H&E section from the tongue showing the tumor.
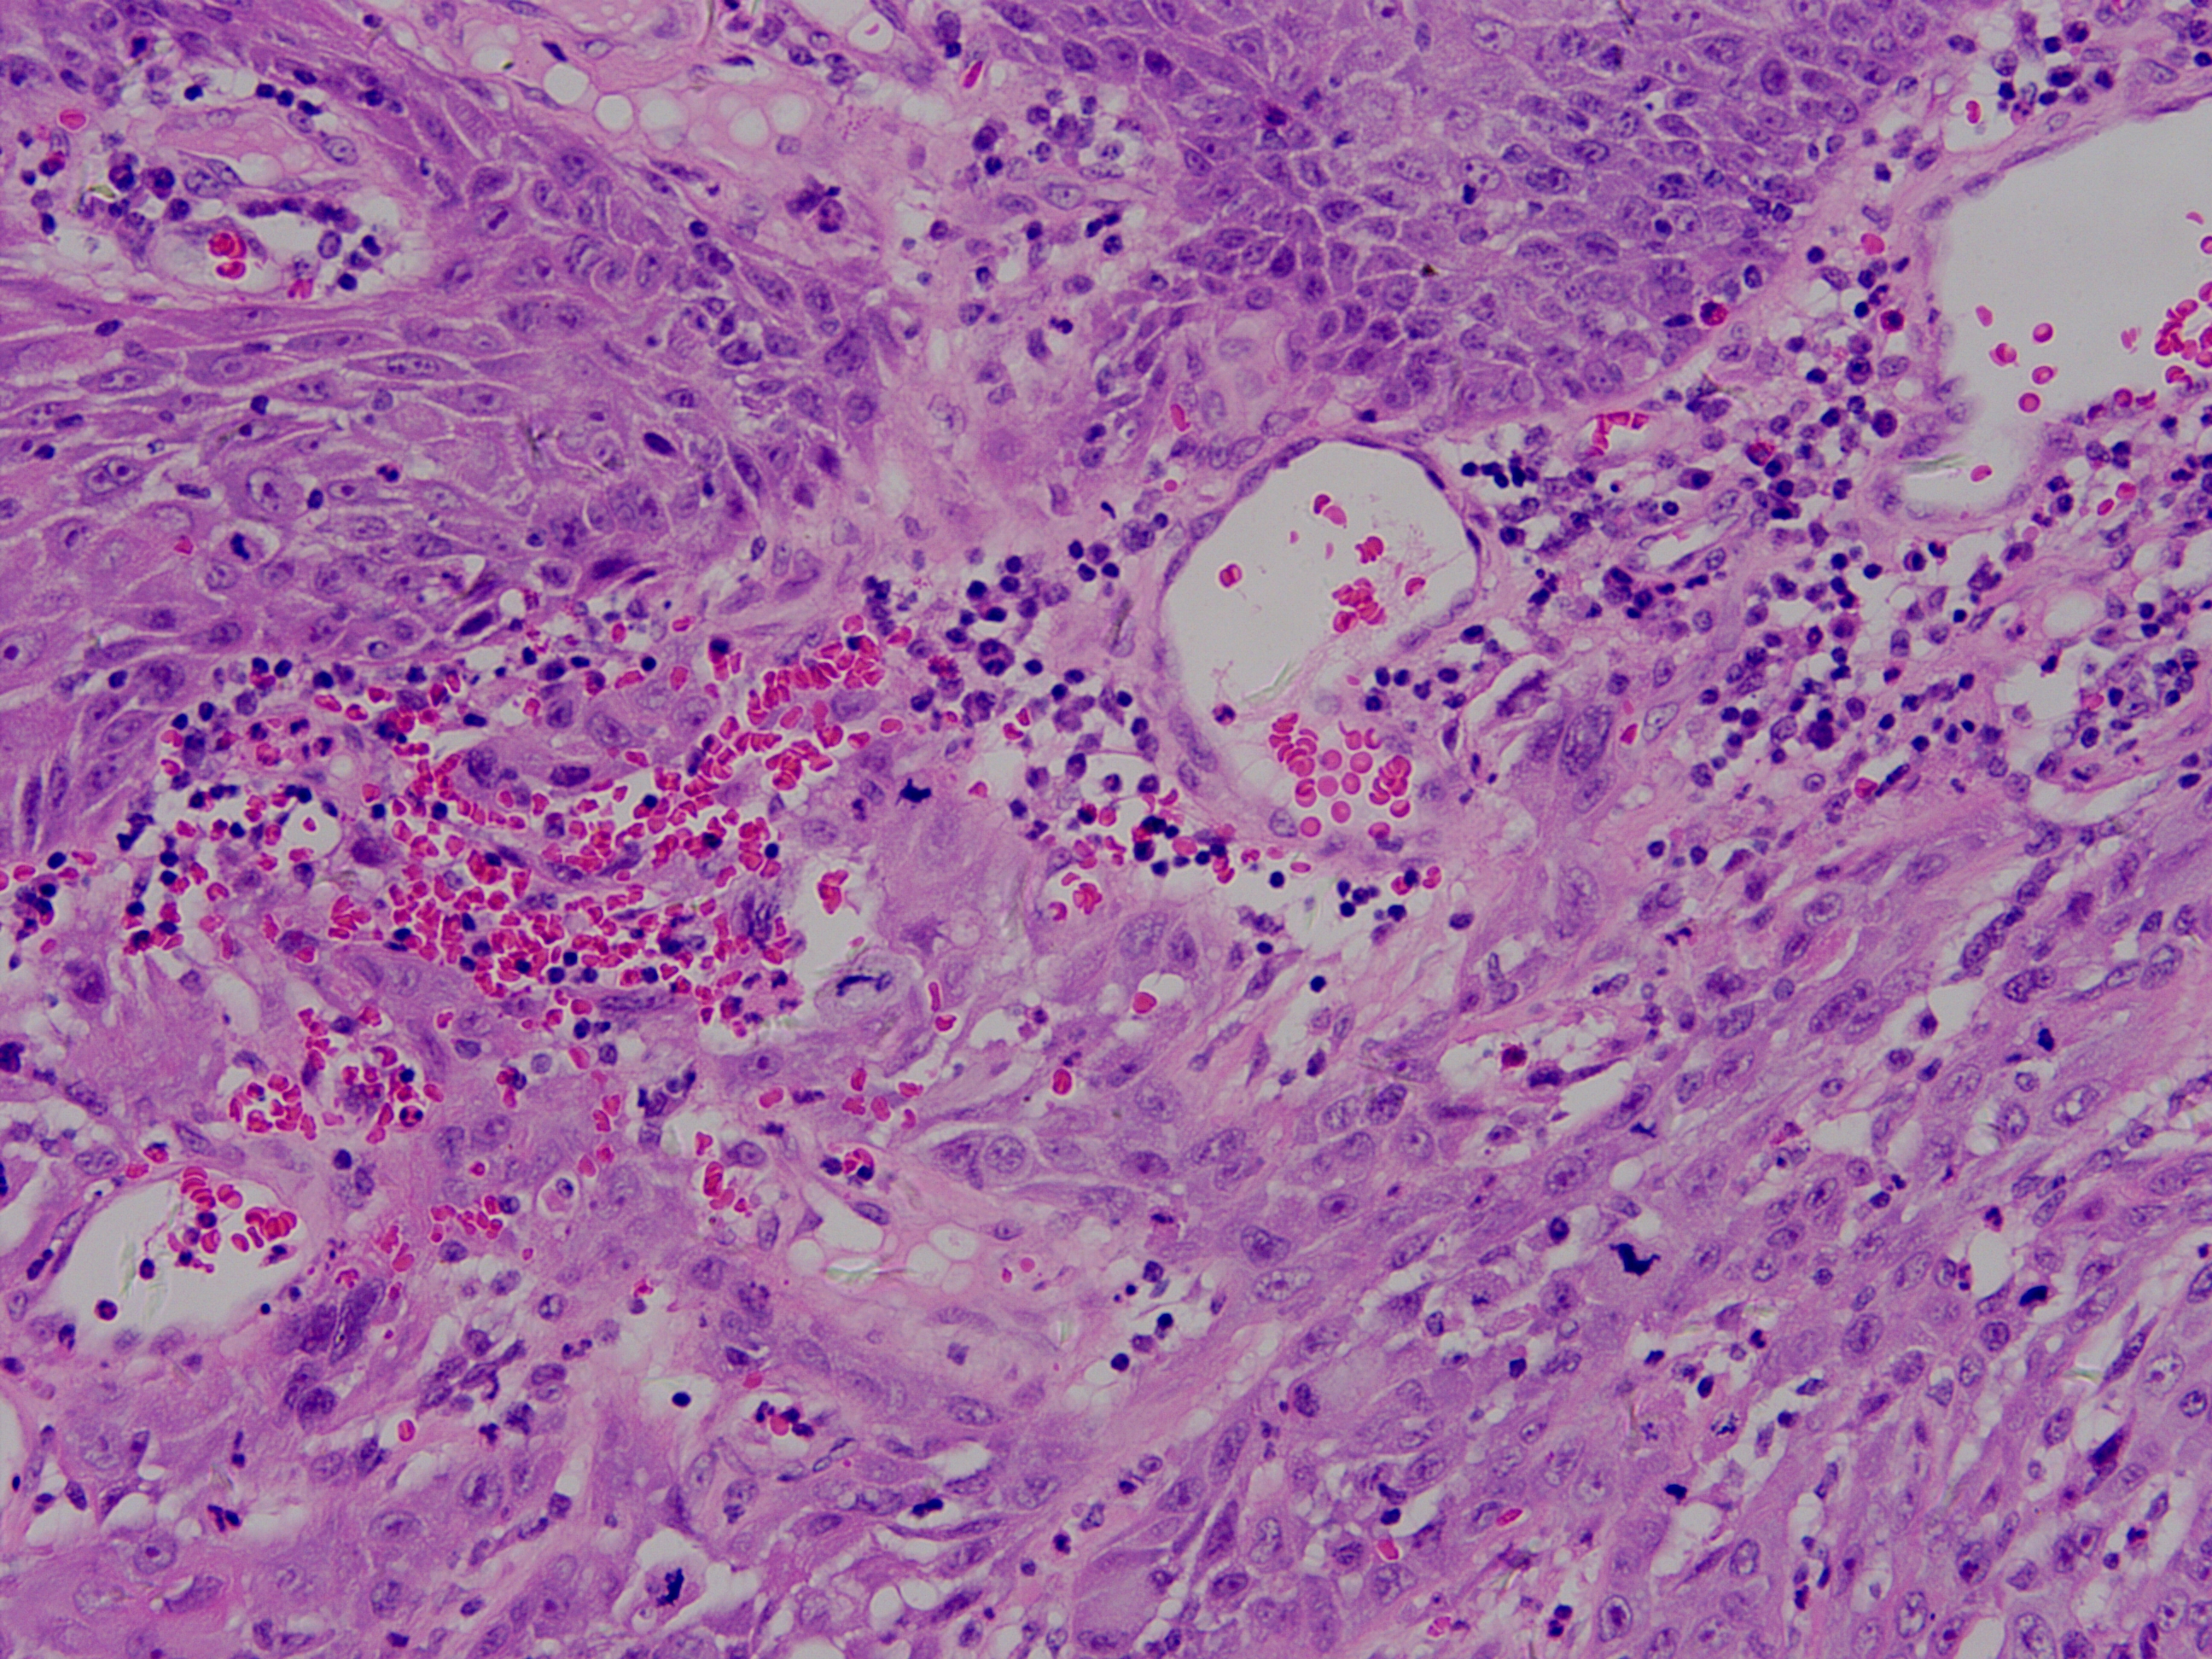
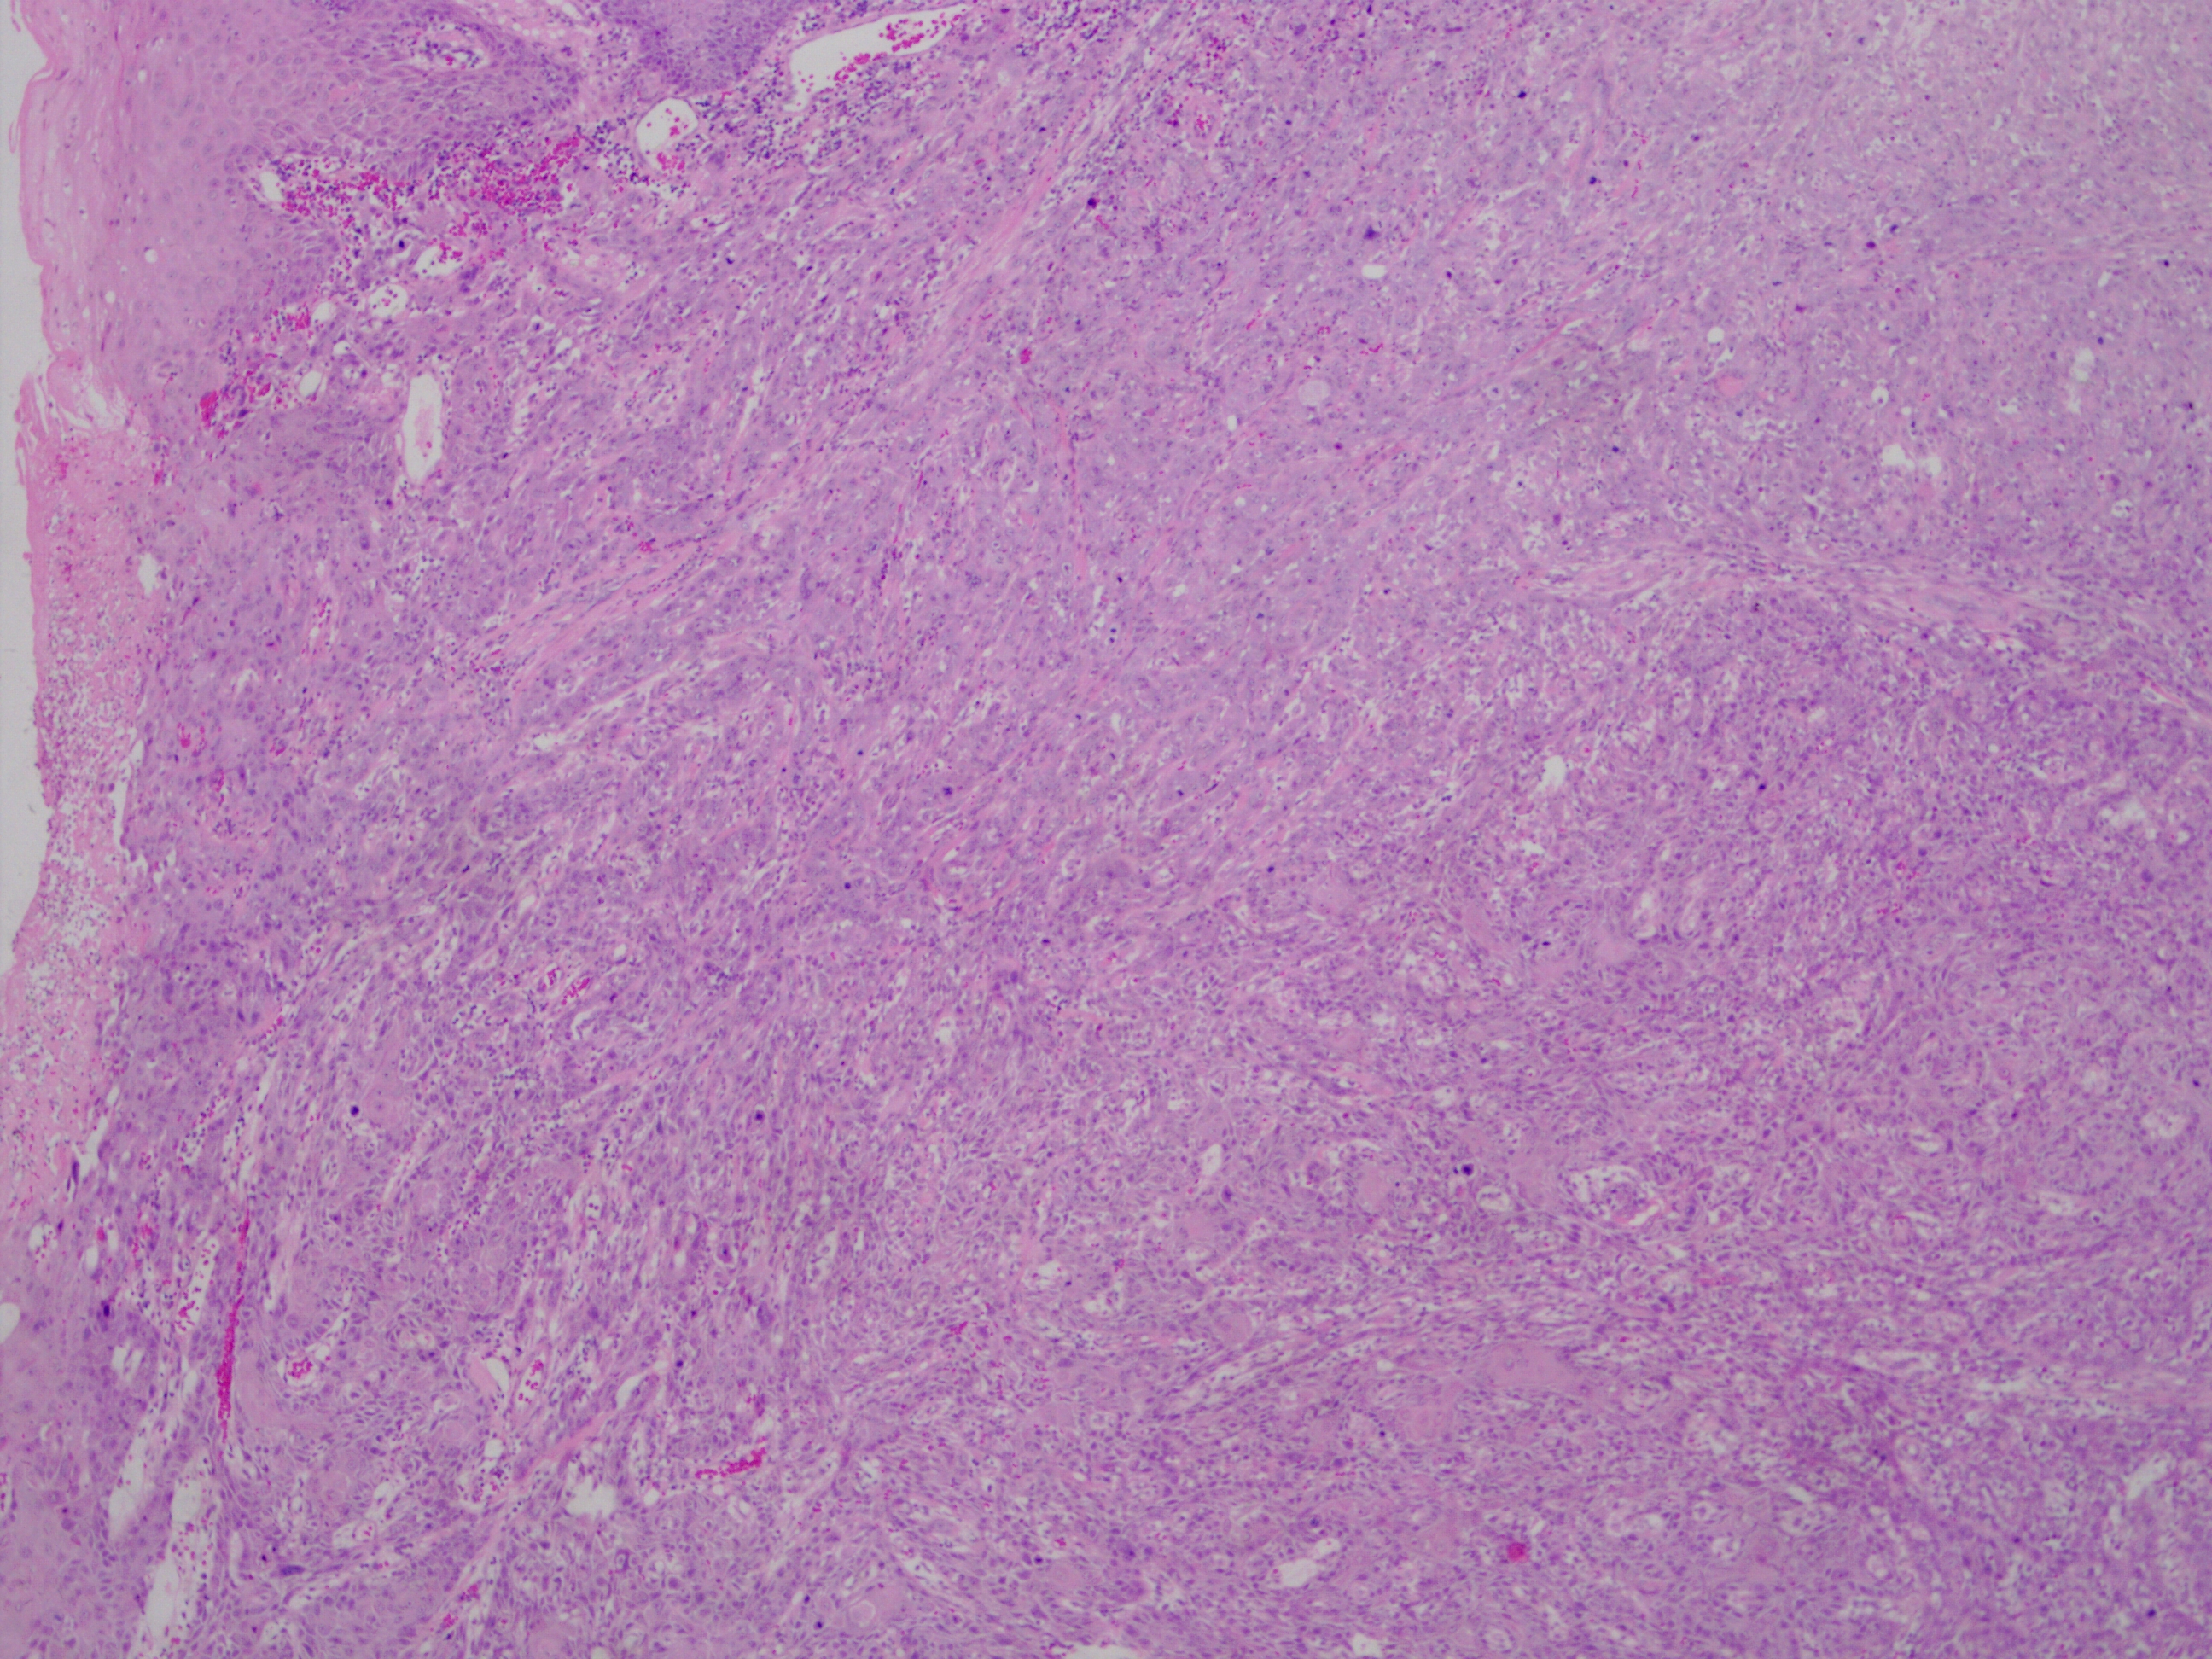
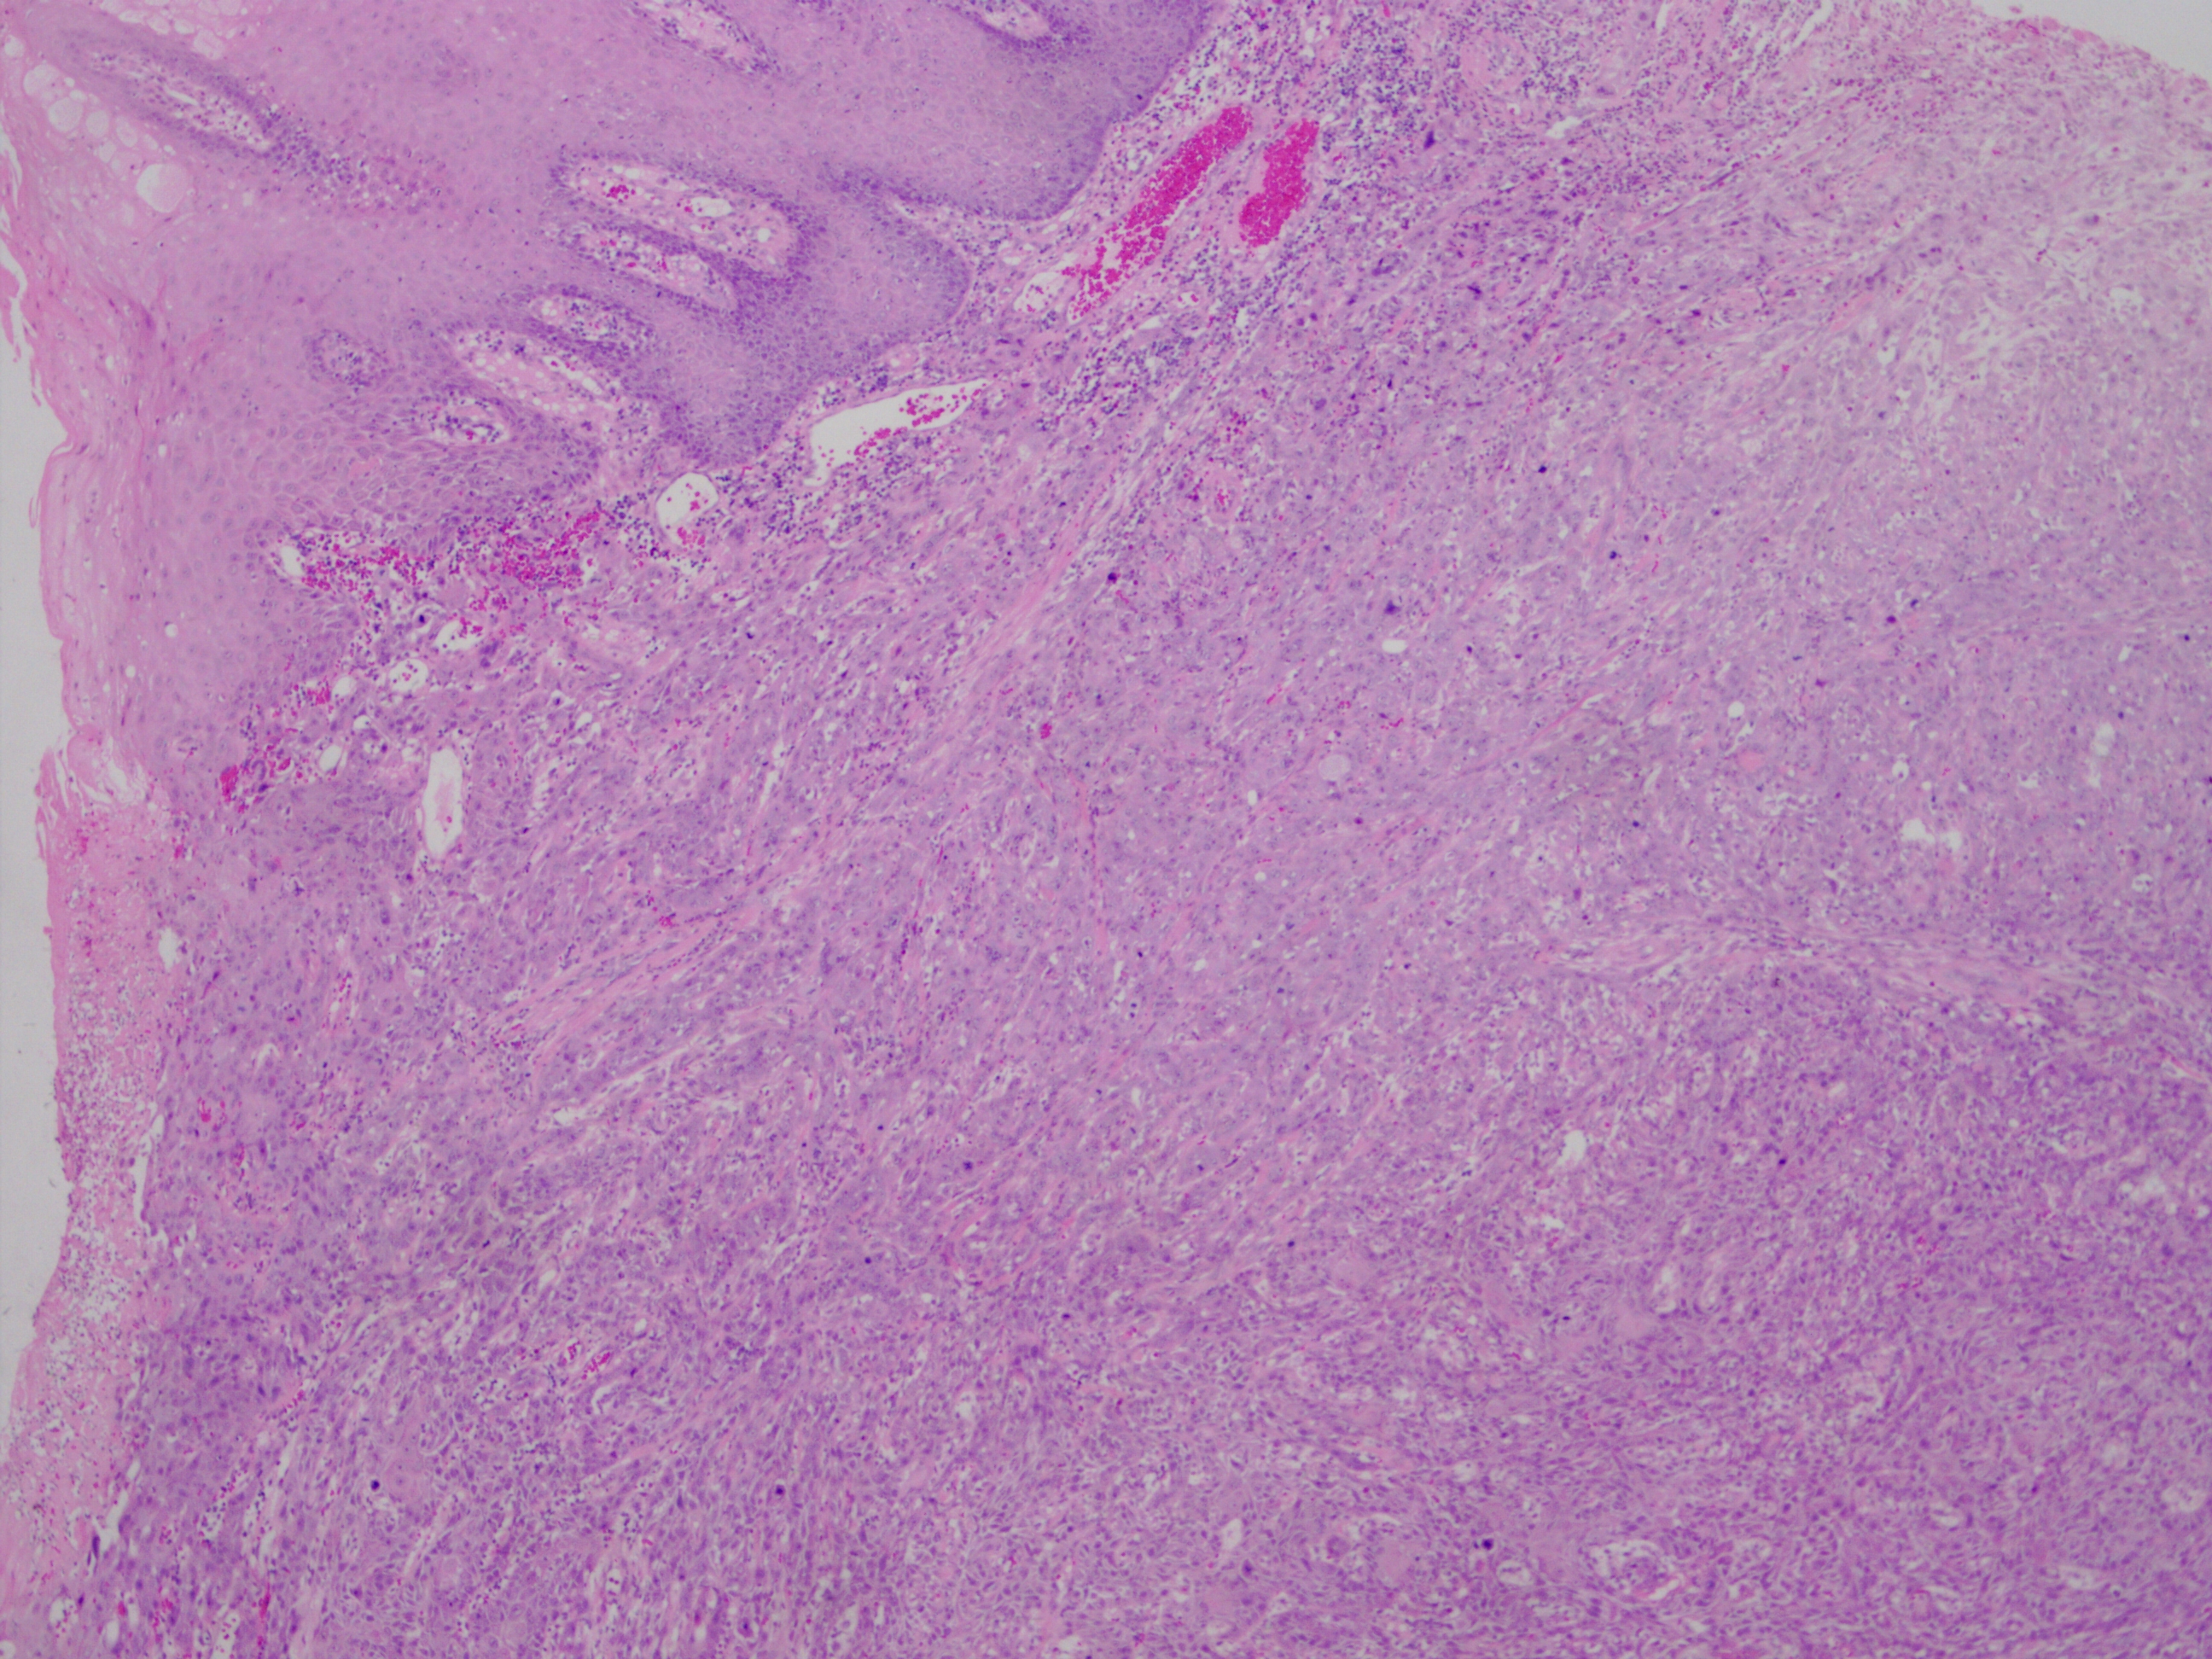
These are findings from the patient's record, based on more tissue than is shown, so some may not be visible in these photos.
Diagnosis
Poorly differentiated oral squamous cell carcinoma.
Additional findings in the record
There is no record of perineural invasion (PNI), intravascular tumor emboli or metastasis to head and neck lymph nodes. The surgical margin was recorded as negative.